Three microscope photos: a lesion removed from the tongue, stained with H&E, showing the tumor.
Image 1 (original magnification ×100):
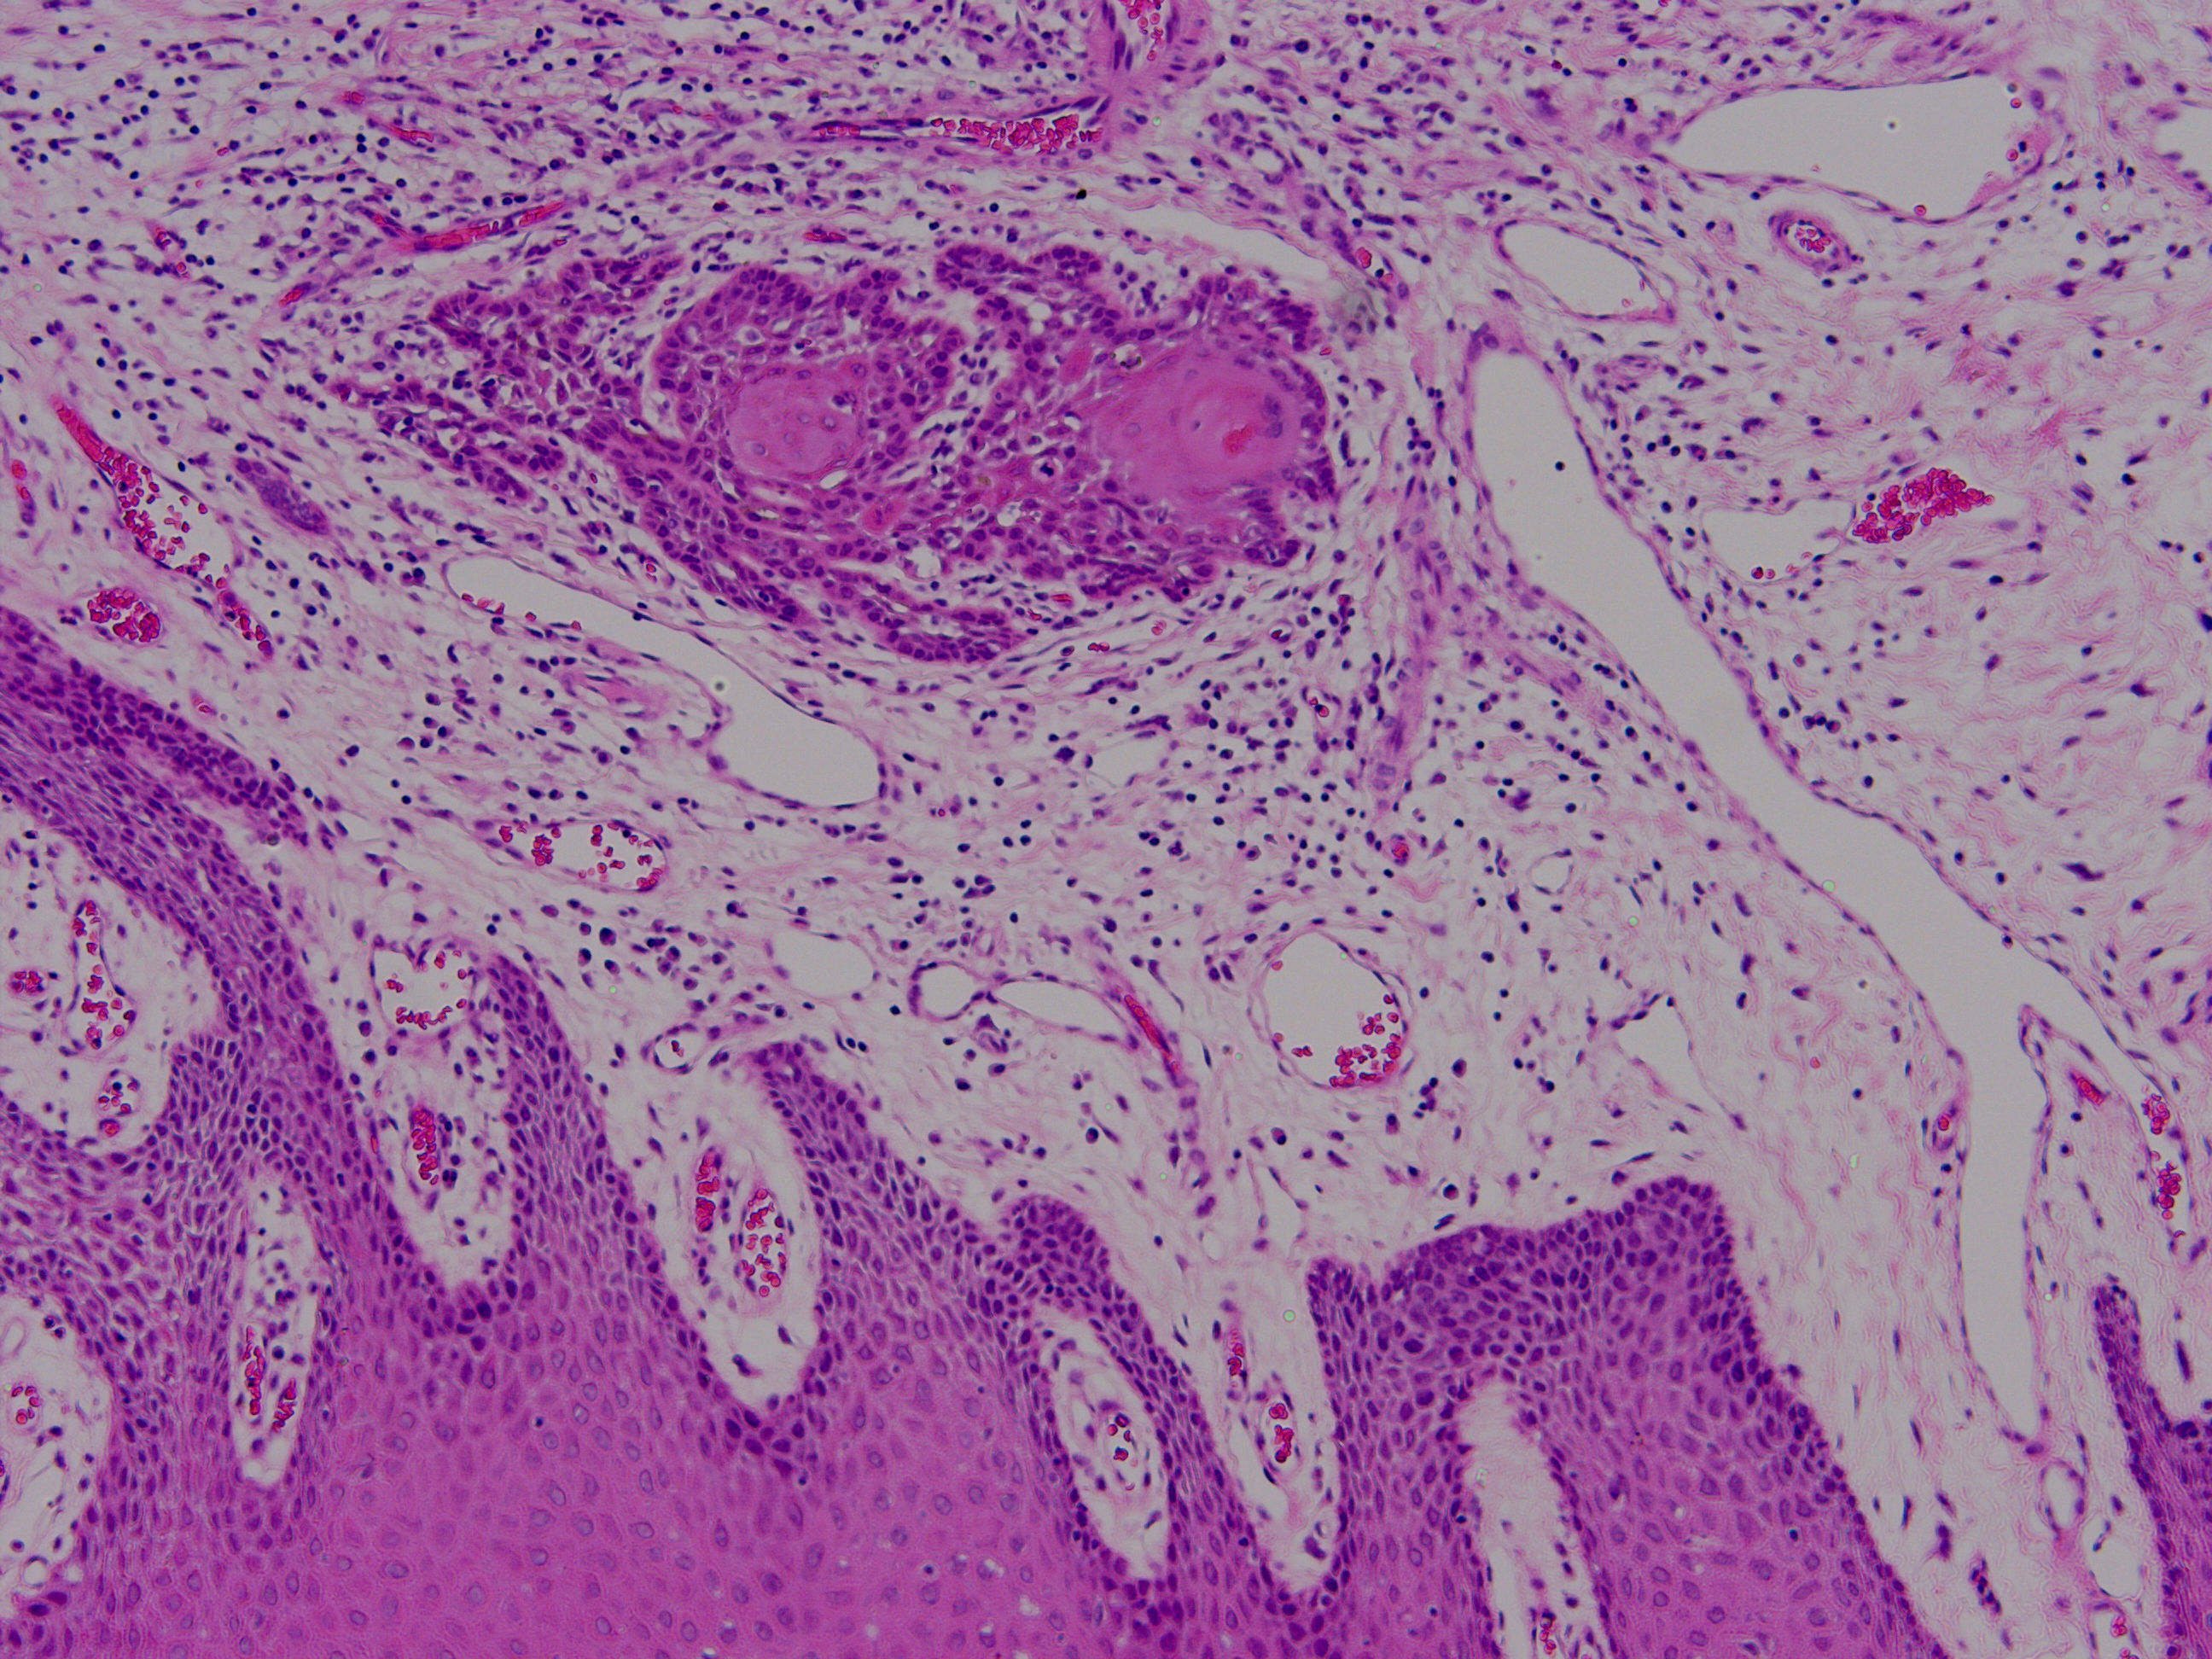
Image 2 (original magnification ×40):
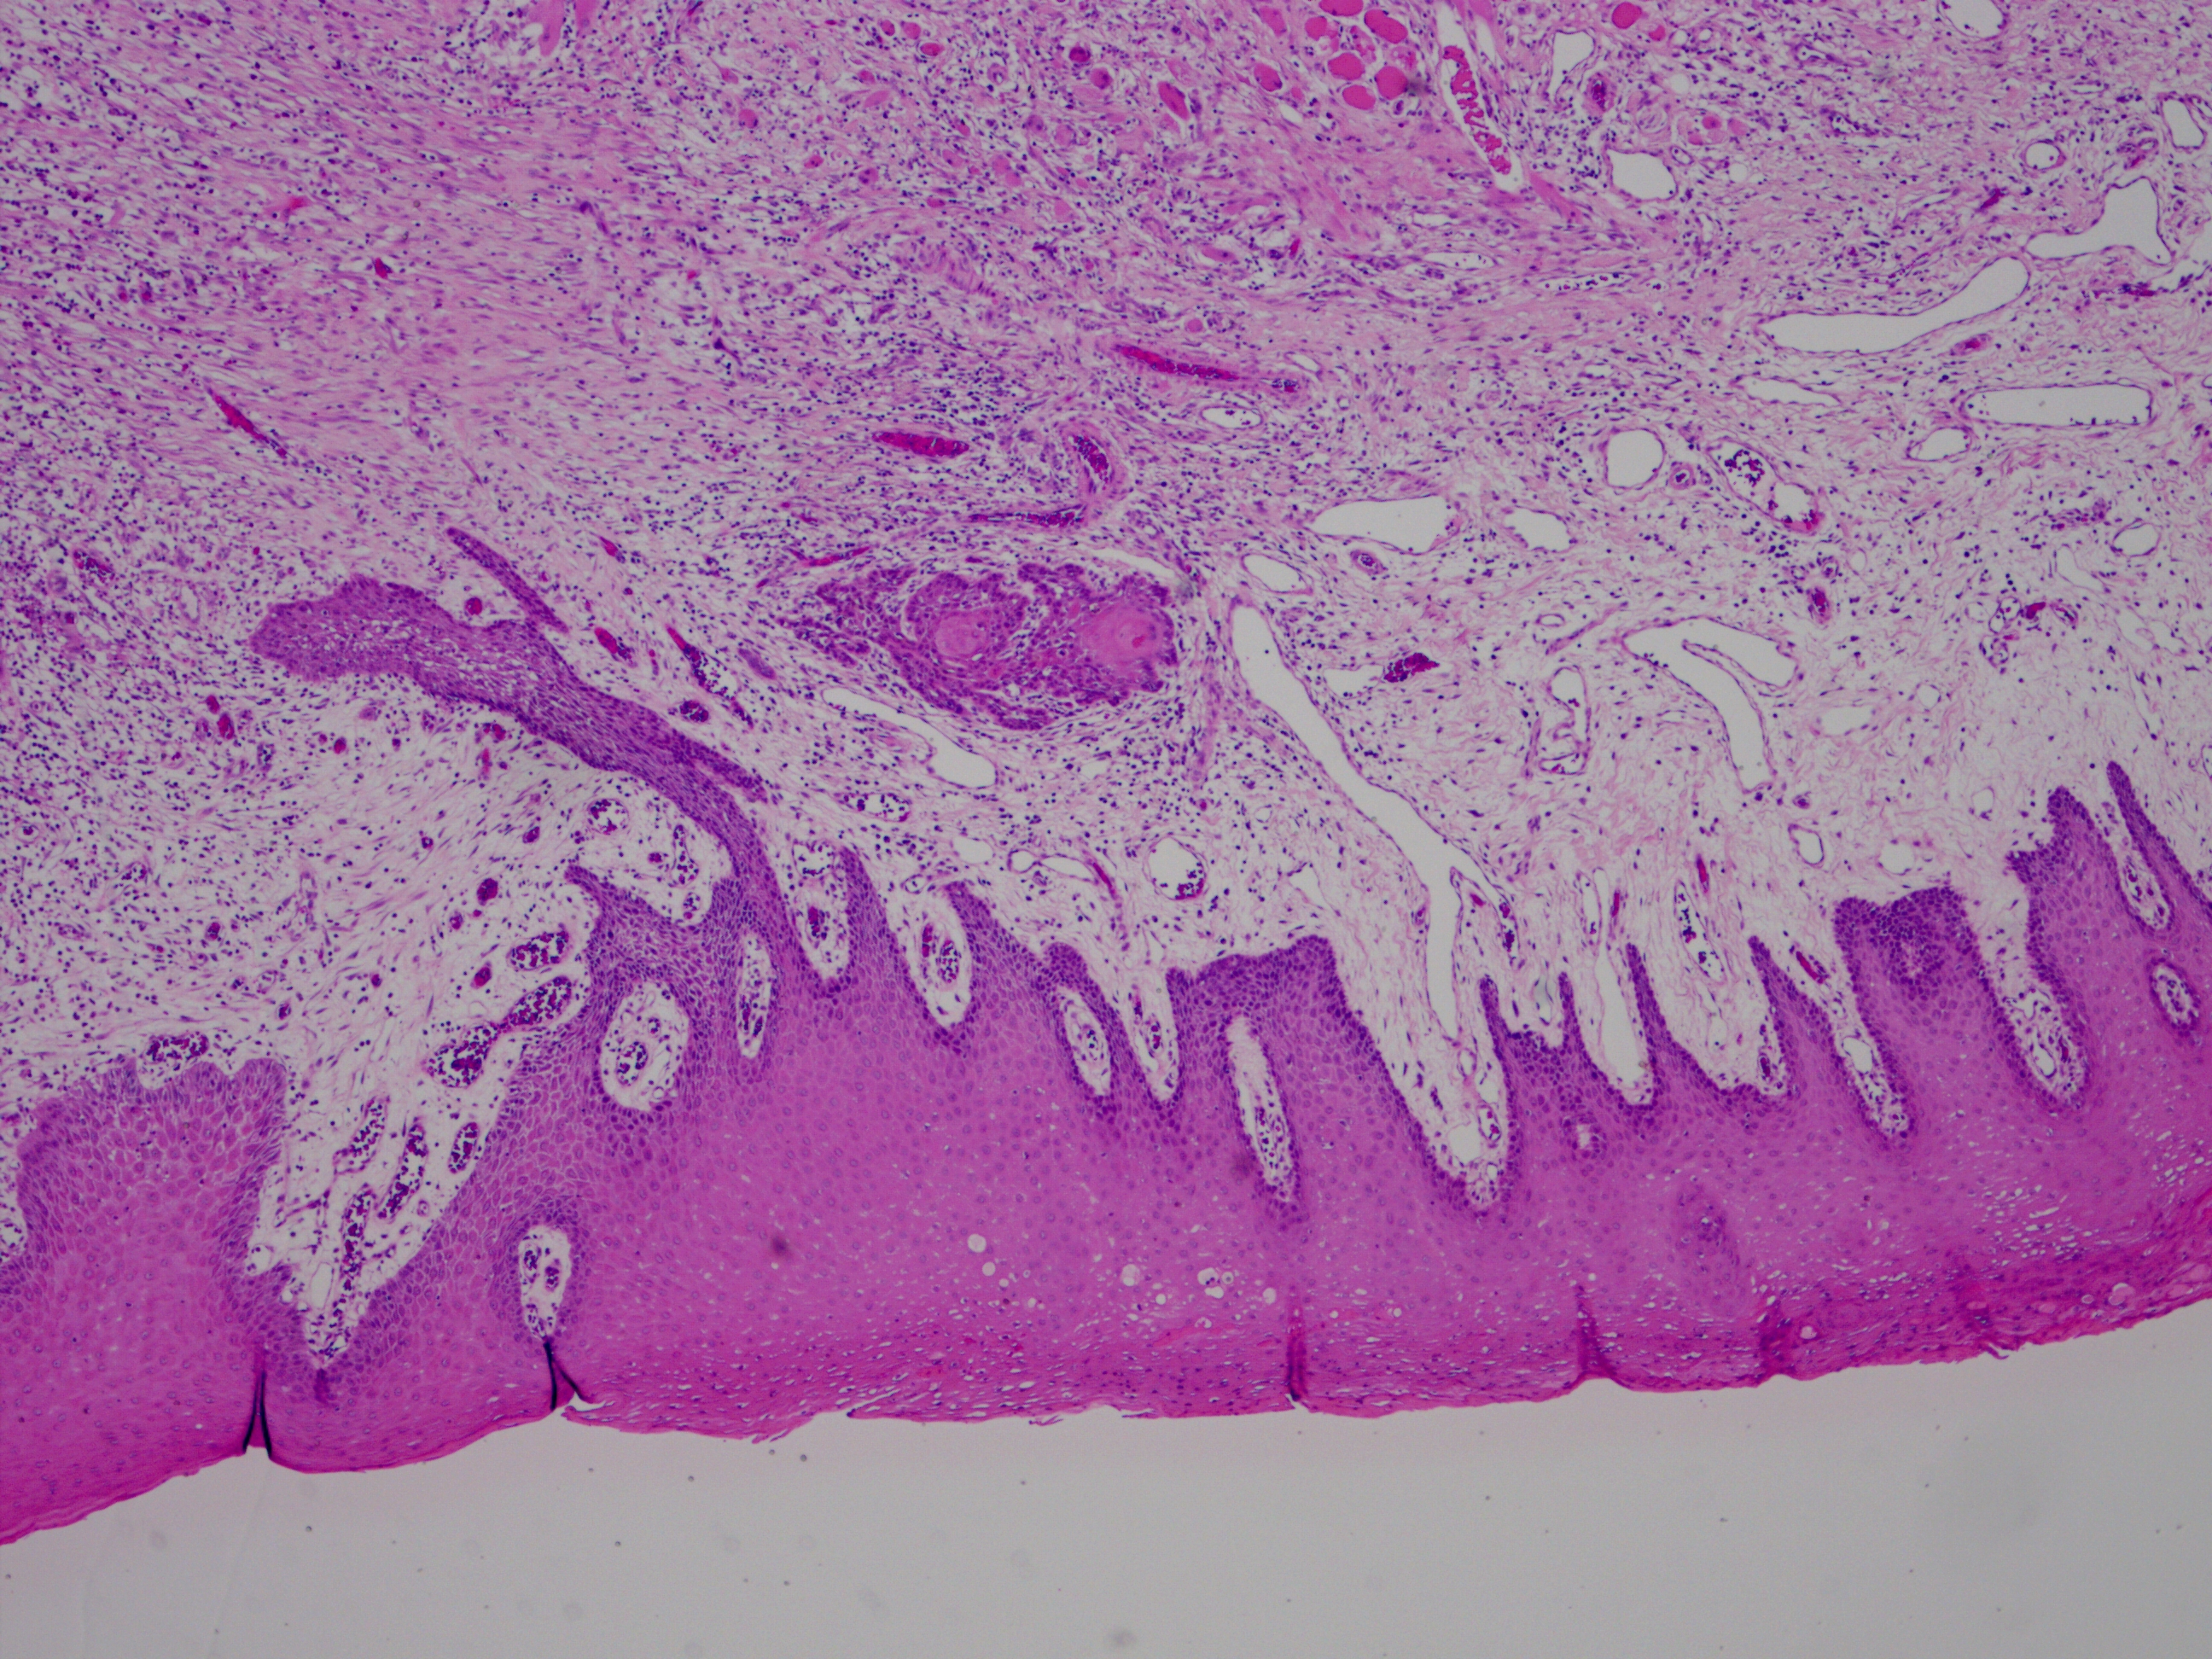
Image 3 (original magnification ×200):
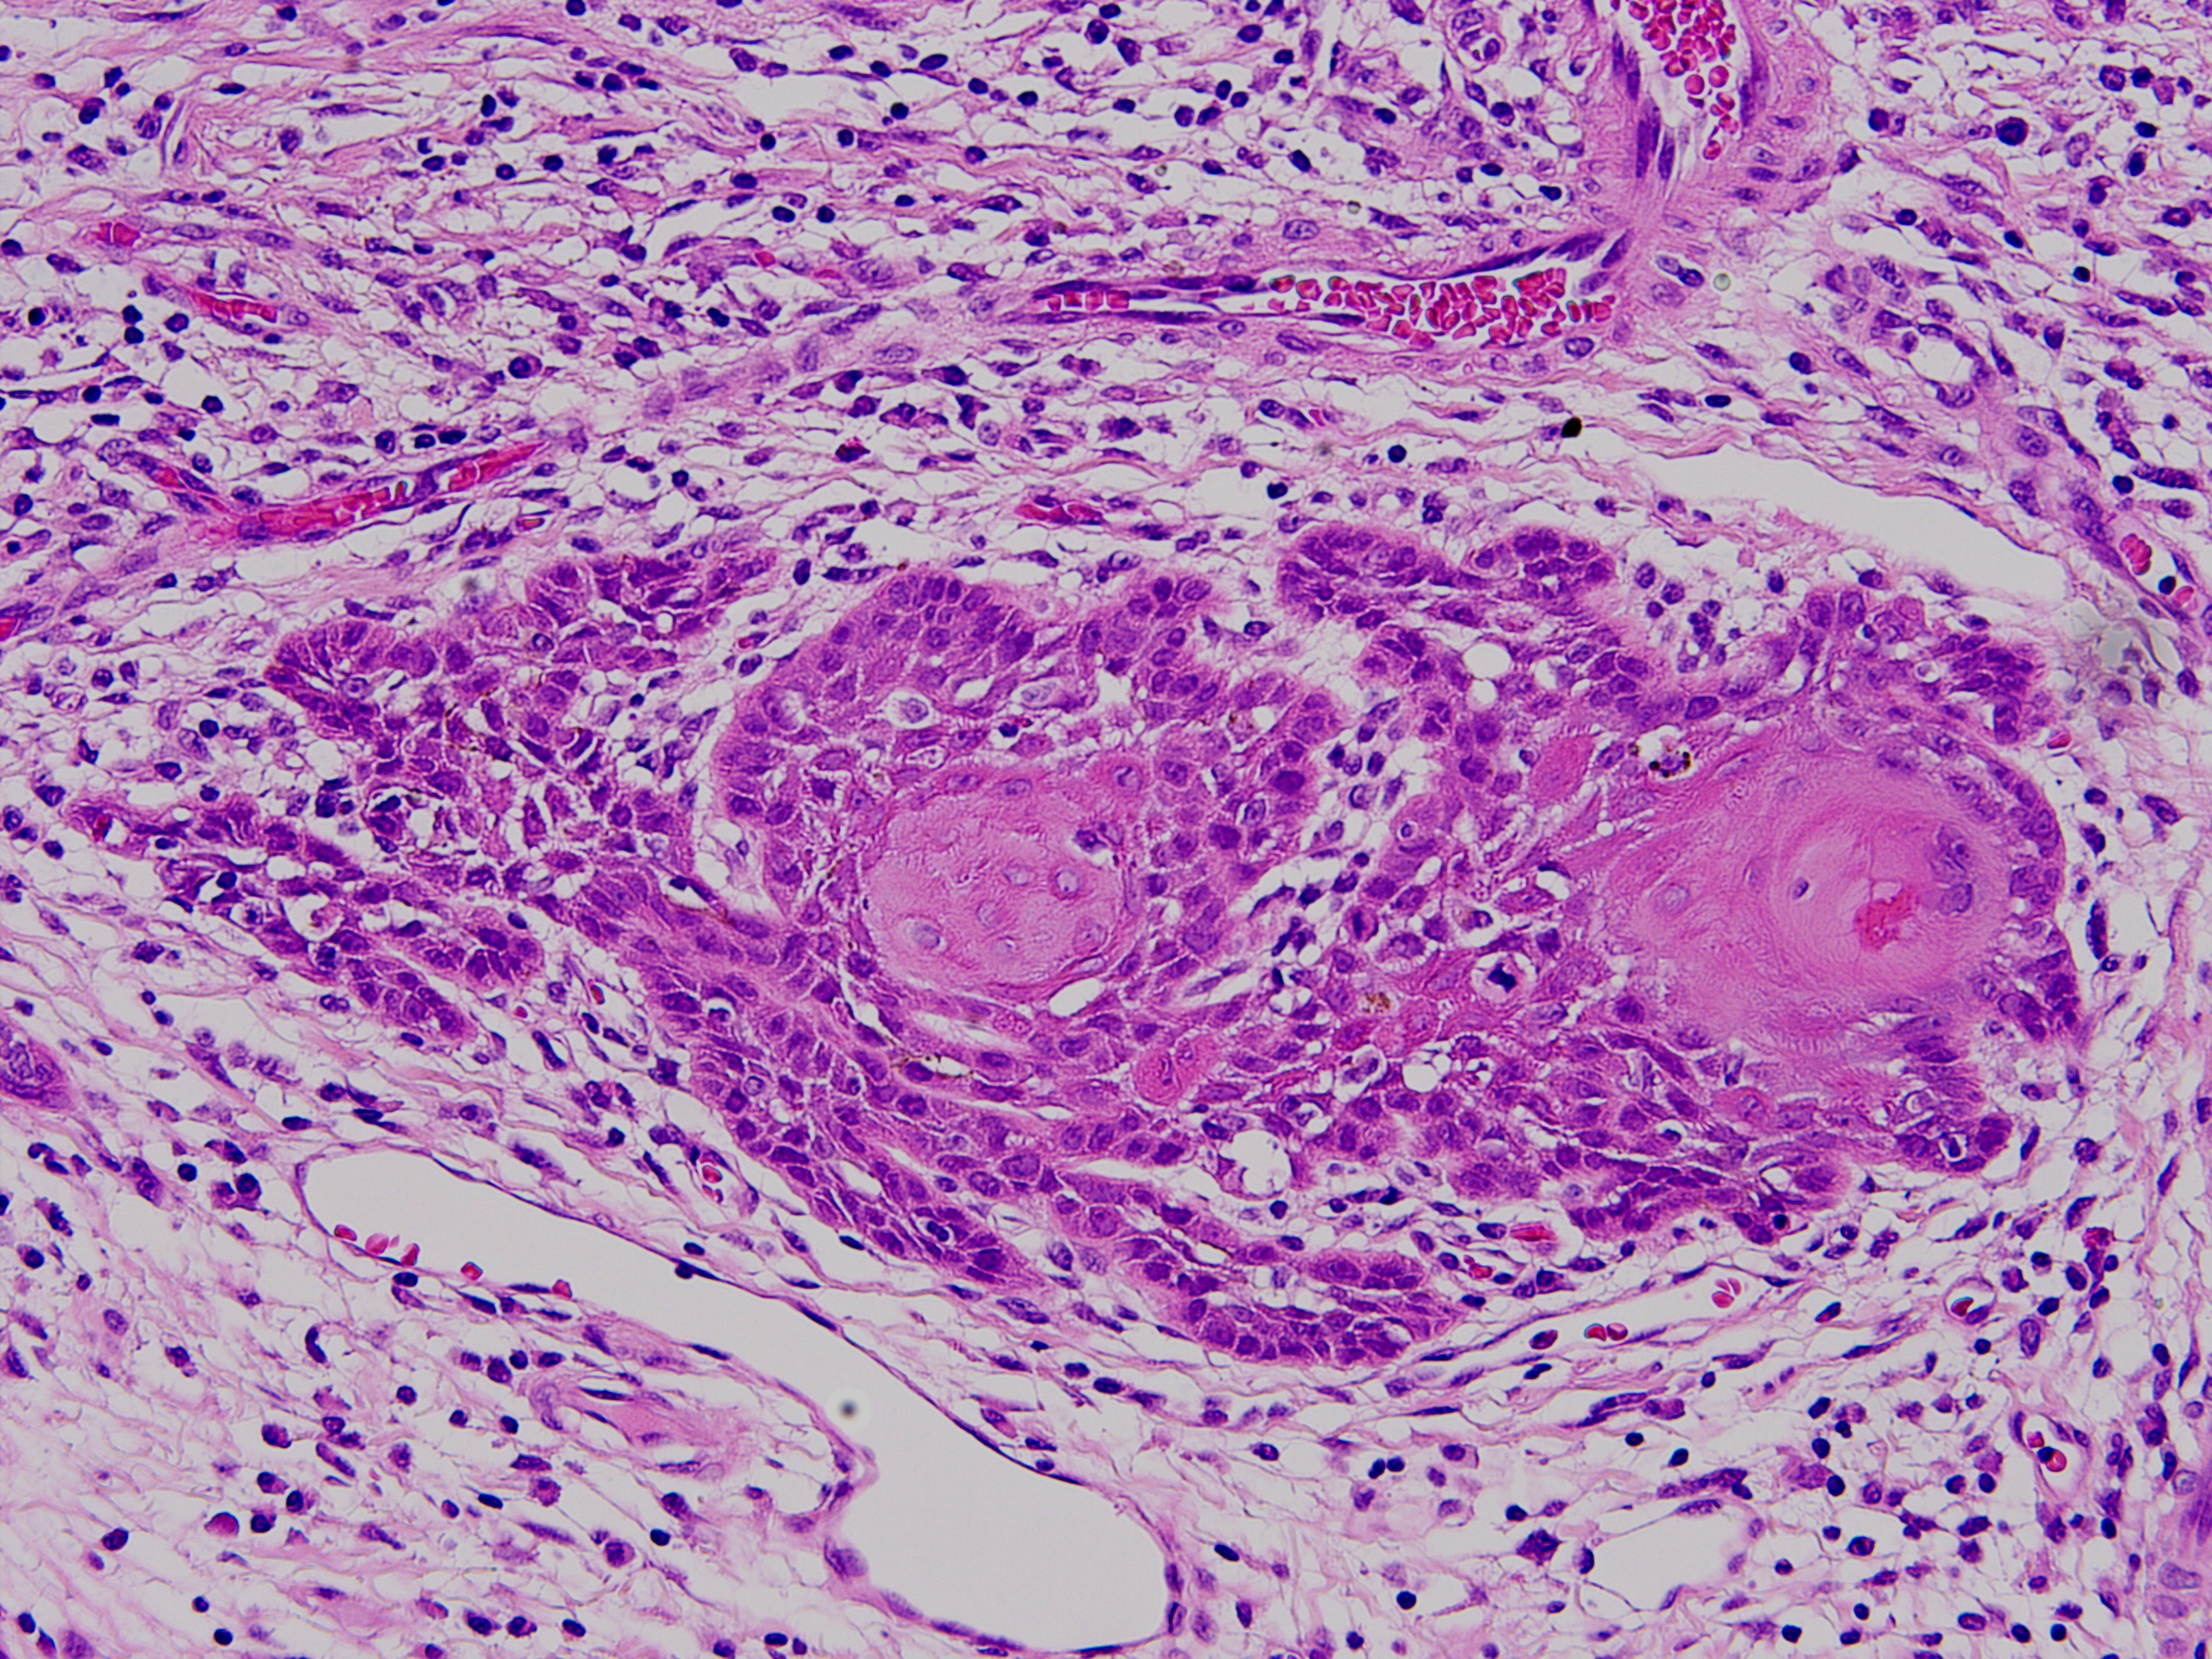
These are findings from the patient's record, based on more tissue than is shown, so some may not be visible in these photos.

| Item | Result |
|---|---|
| Diagnosis | oral squamous cell carcinoma |
| Tumor differentiation | well differentiated |
| Perineural invasion | not noted |
| Intravascular tumor emboli | not noted |
| Lymph node metastasis | not noted |
| Surgical margin | clear of tumor |